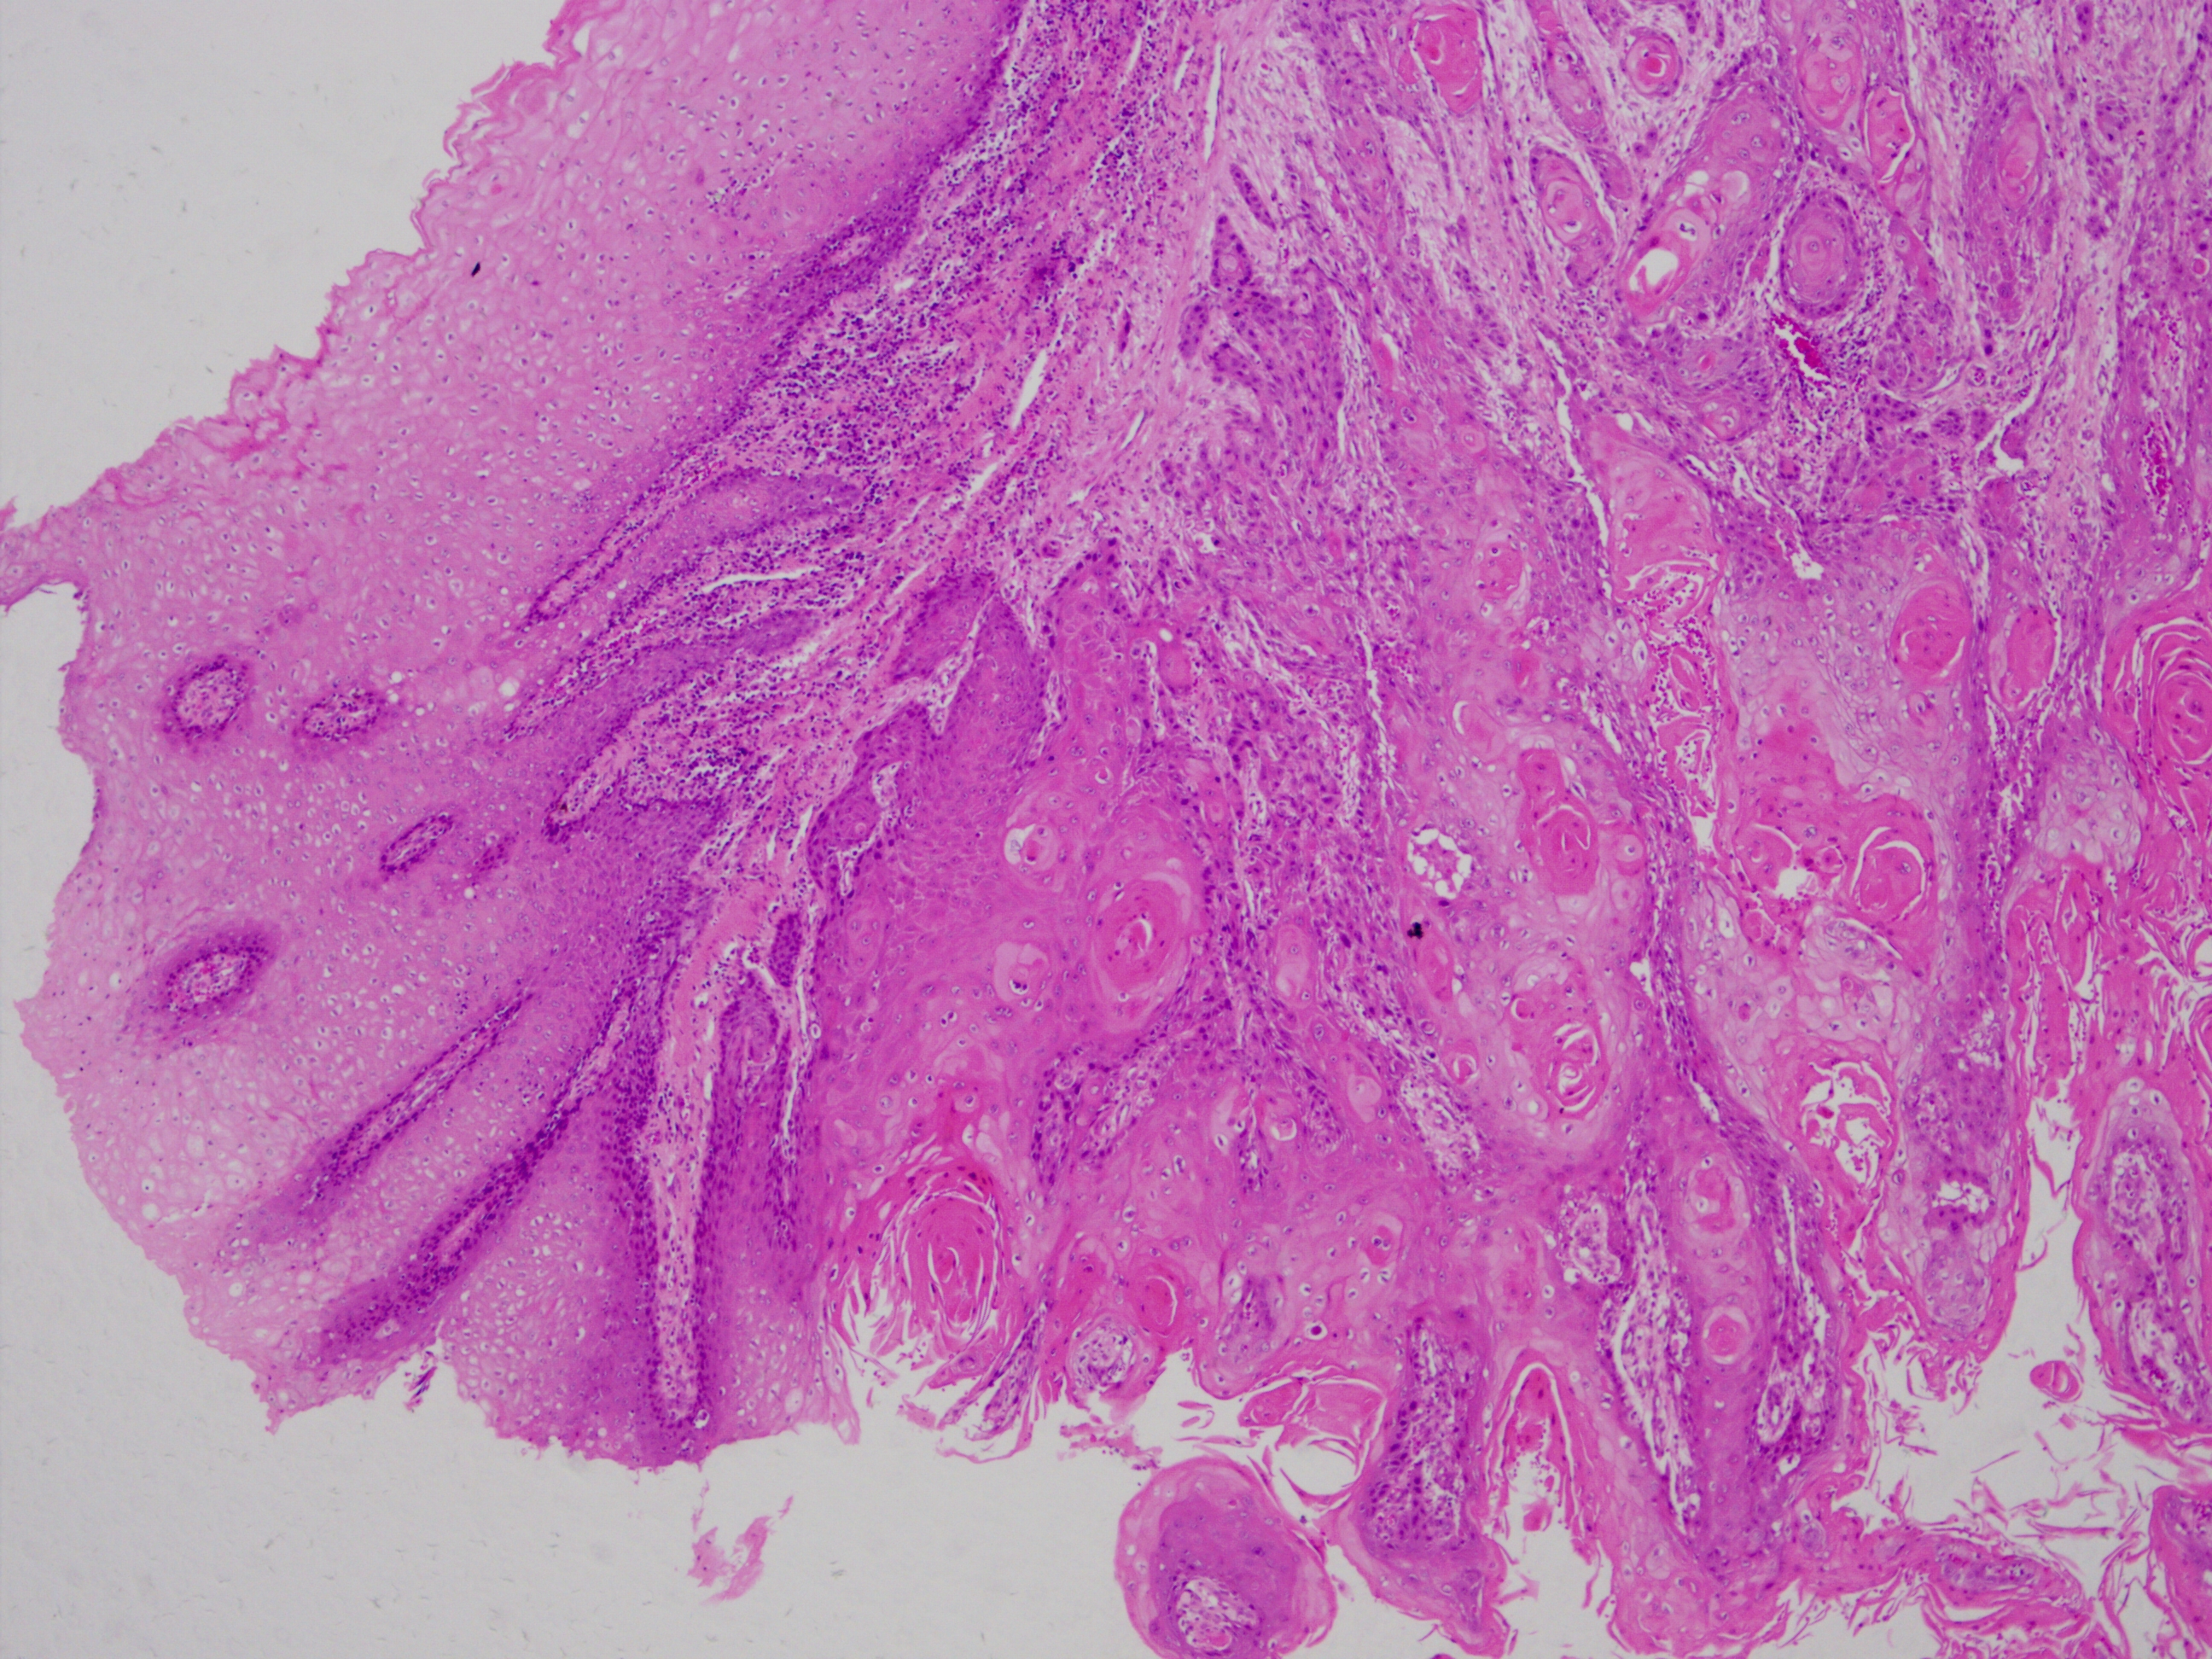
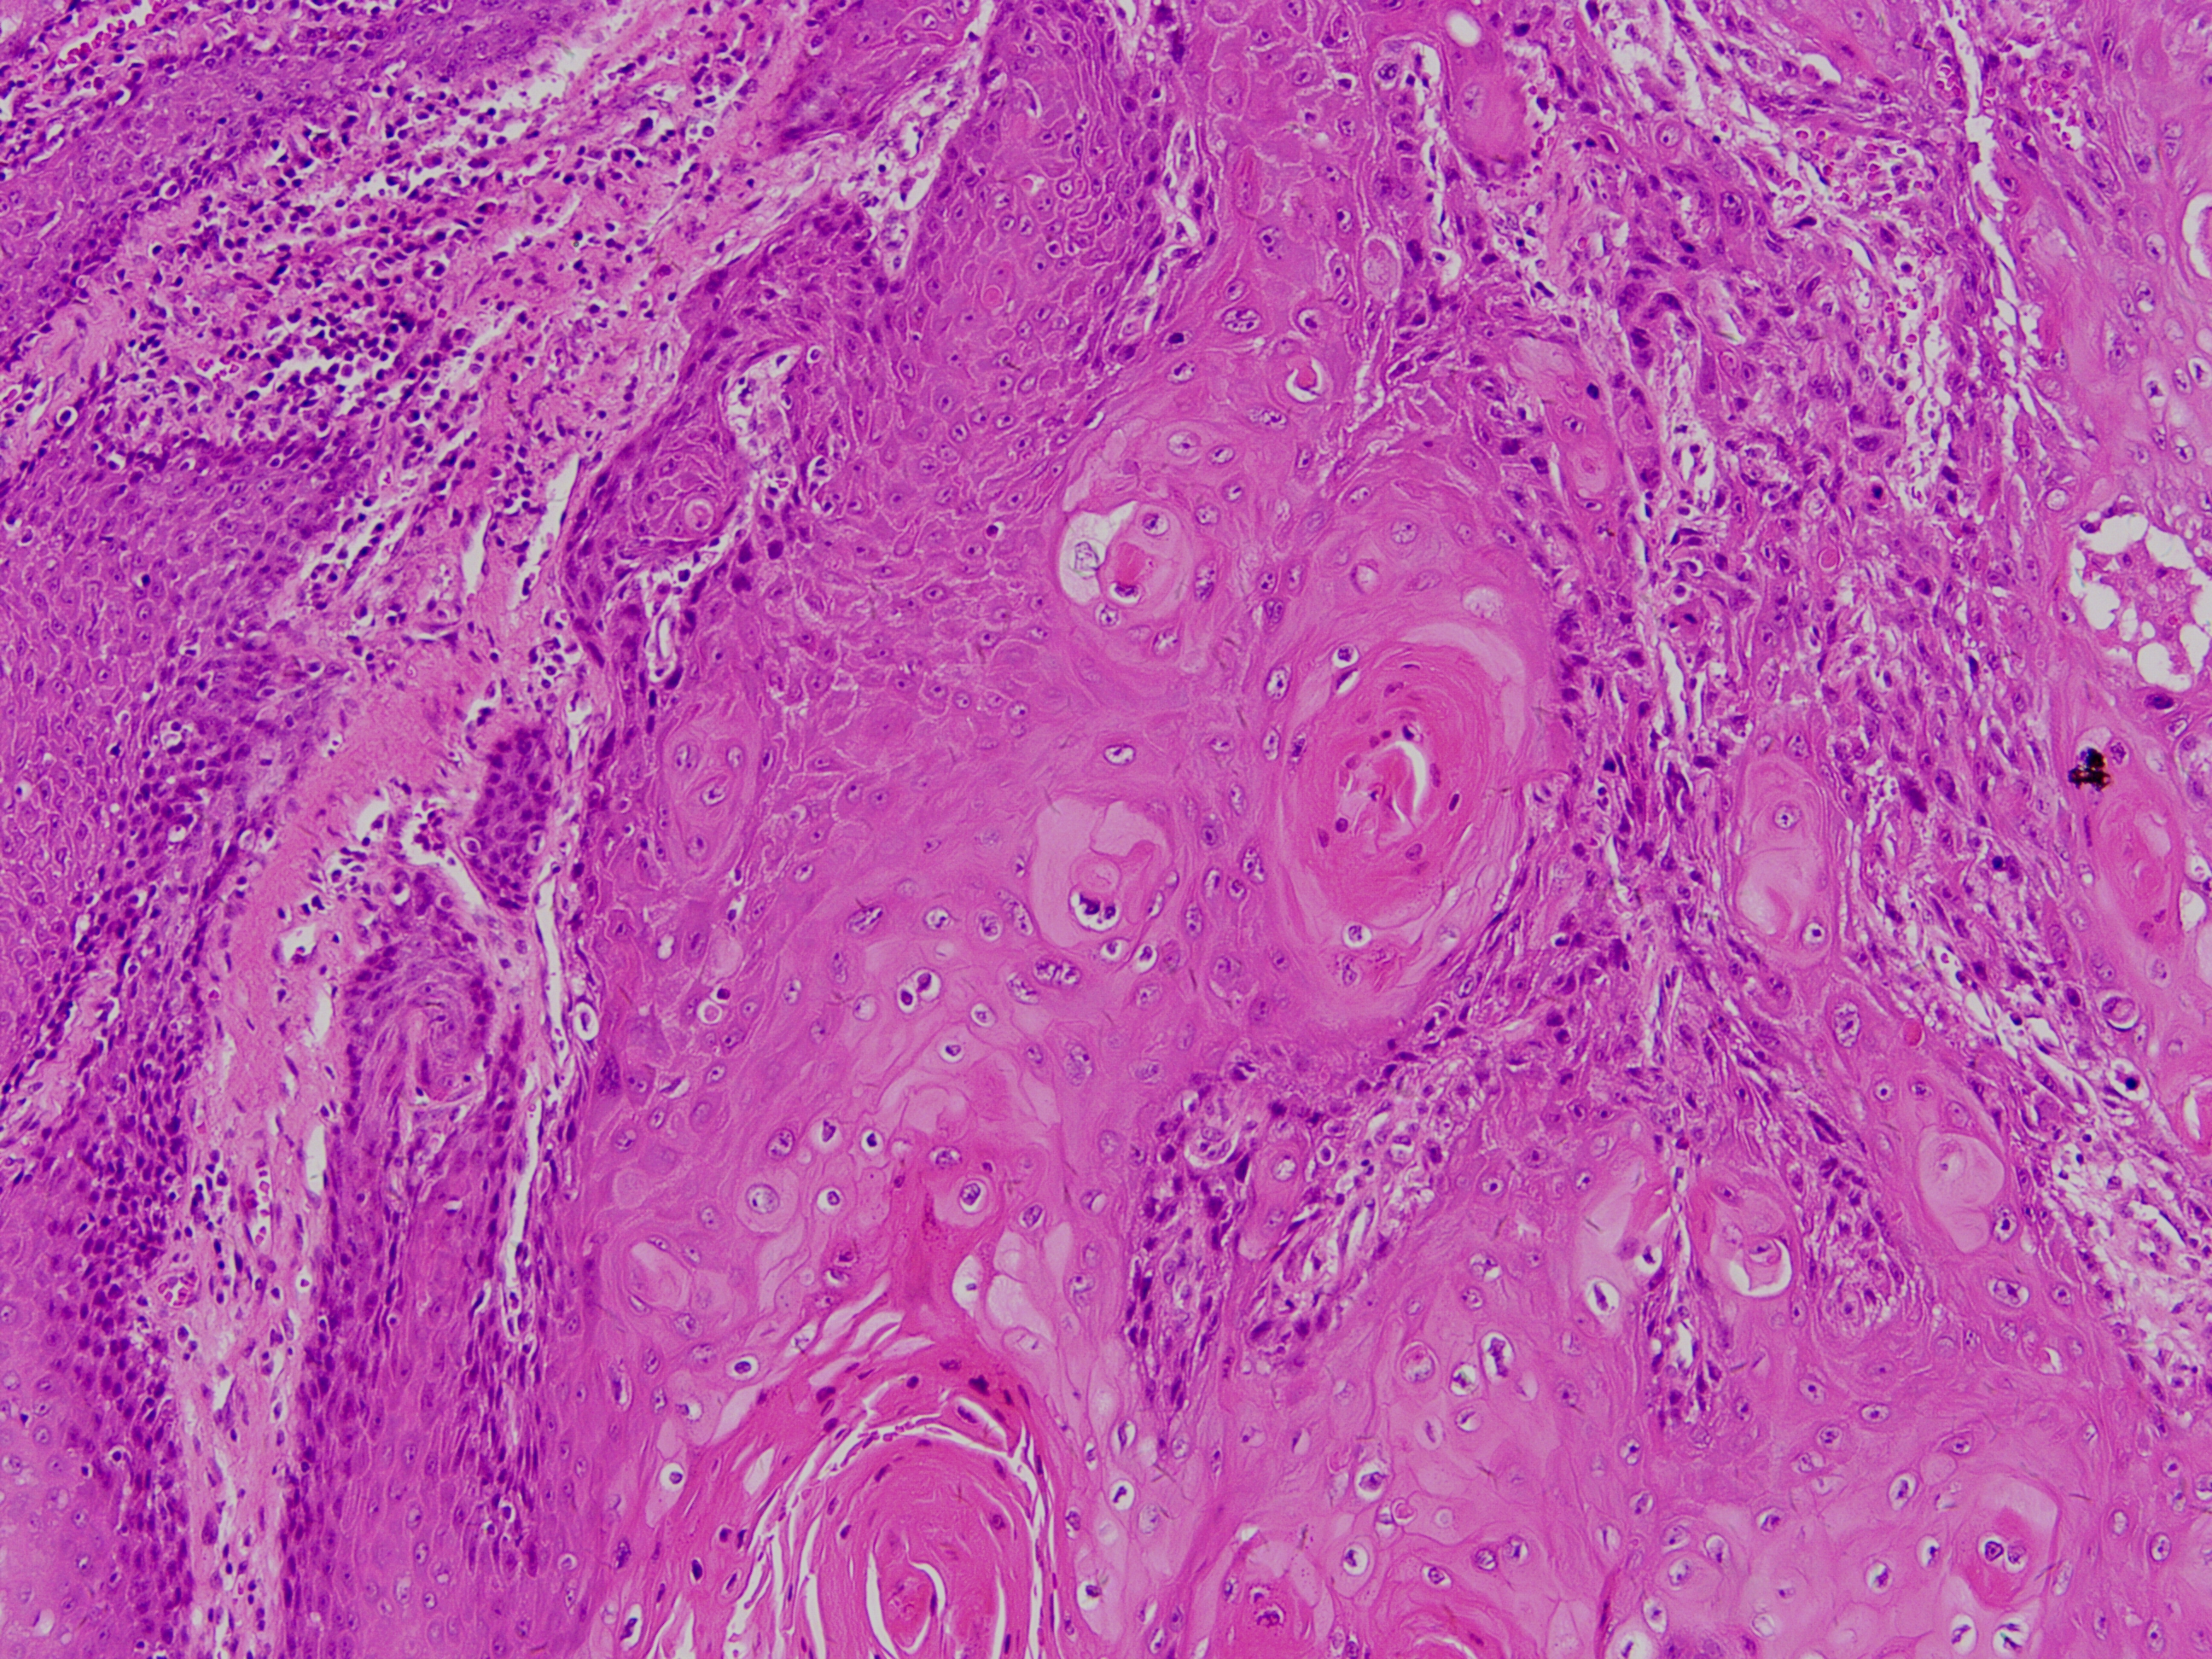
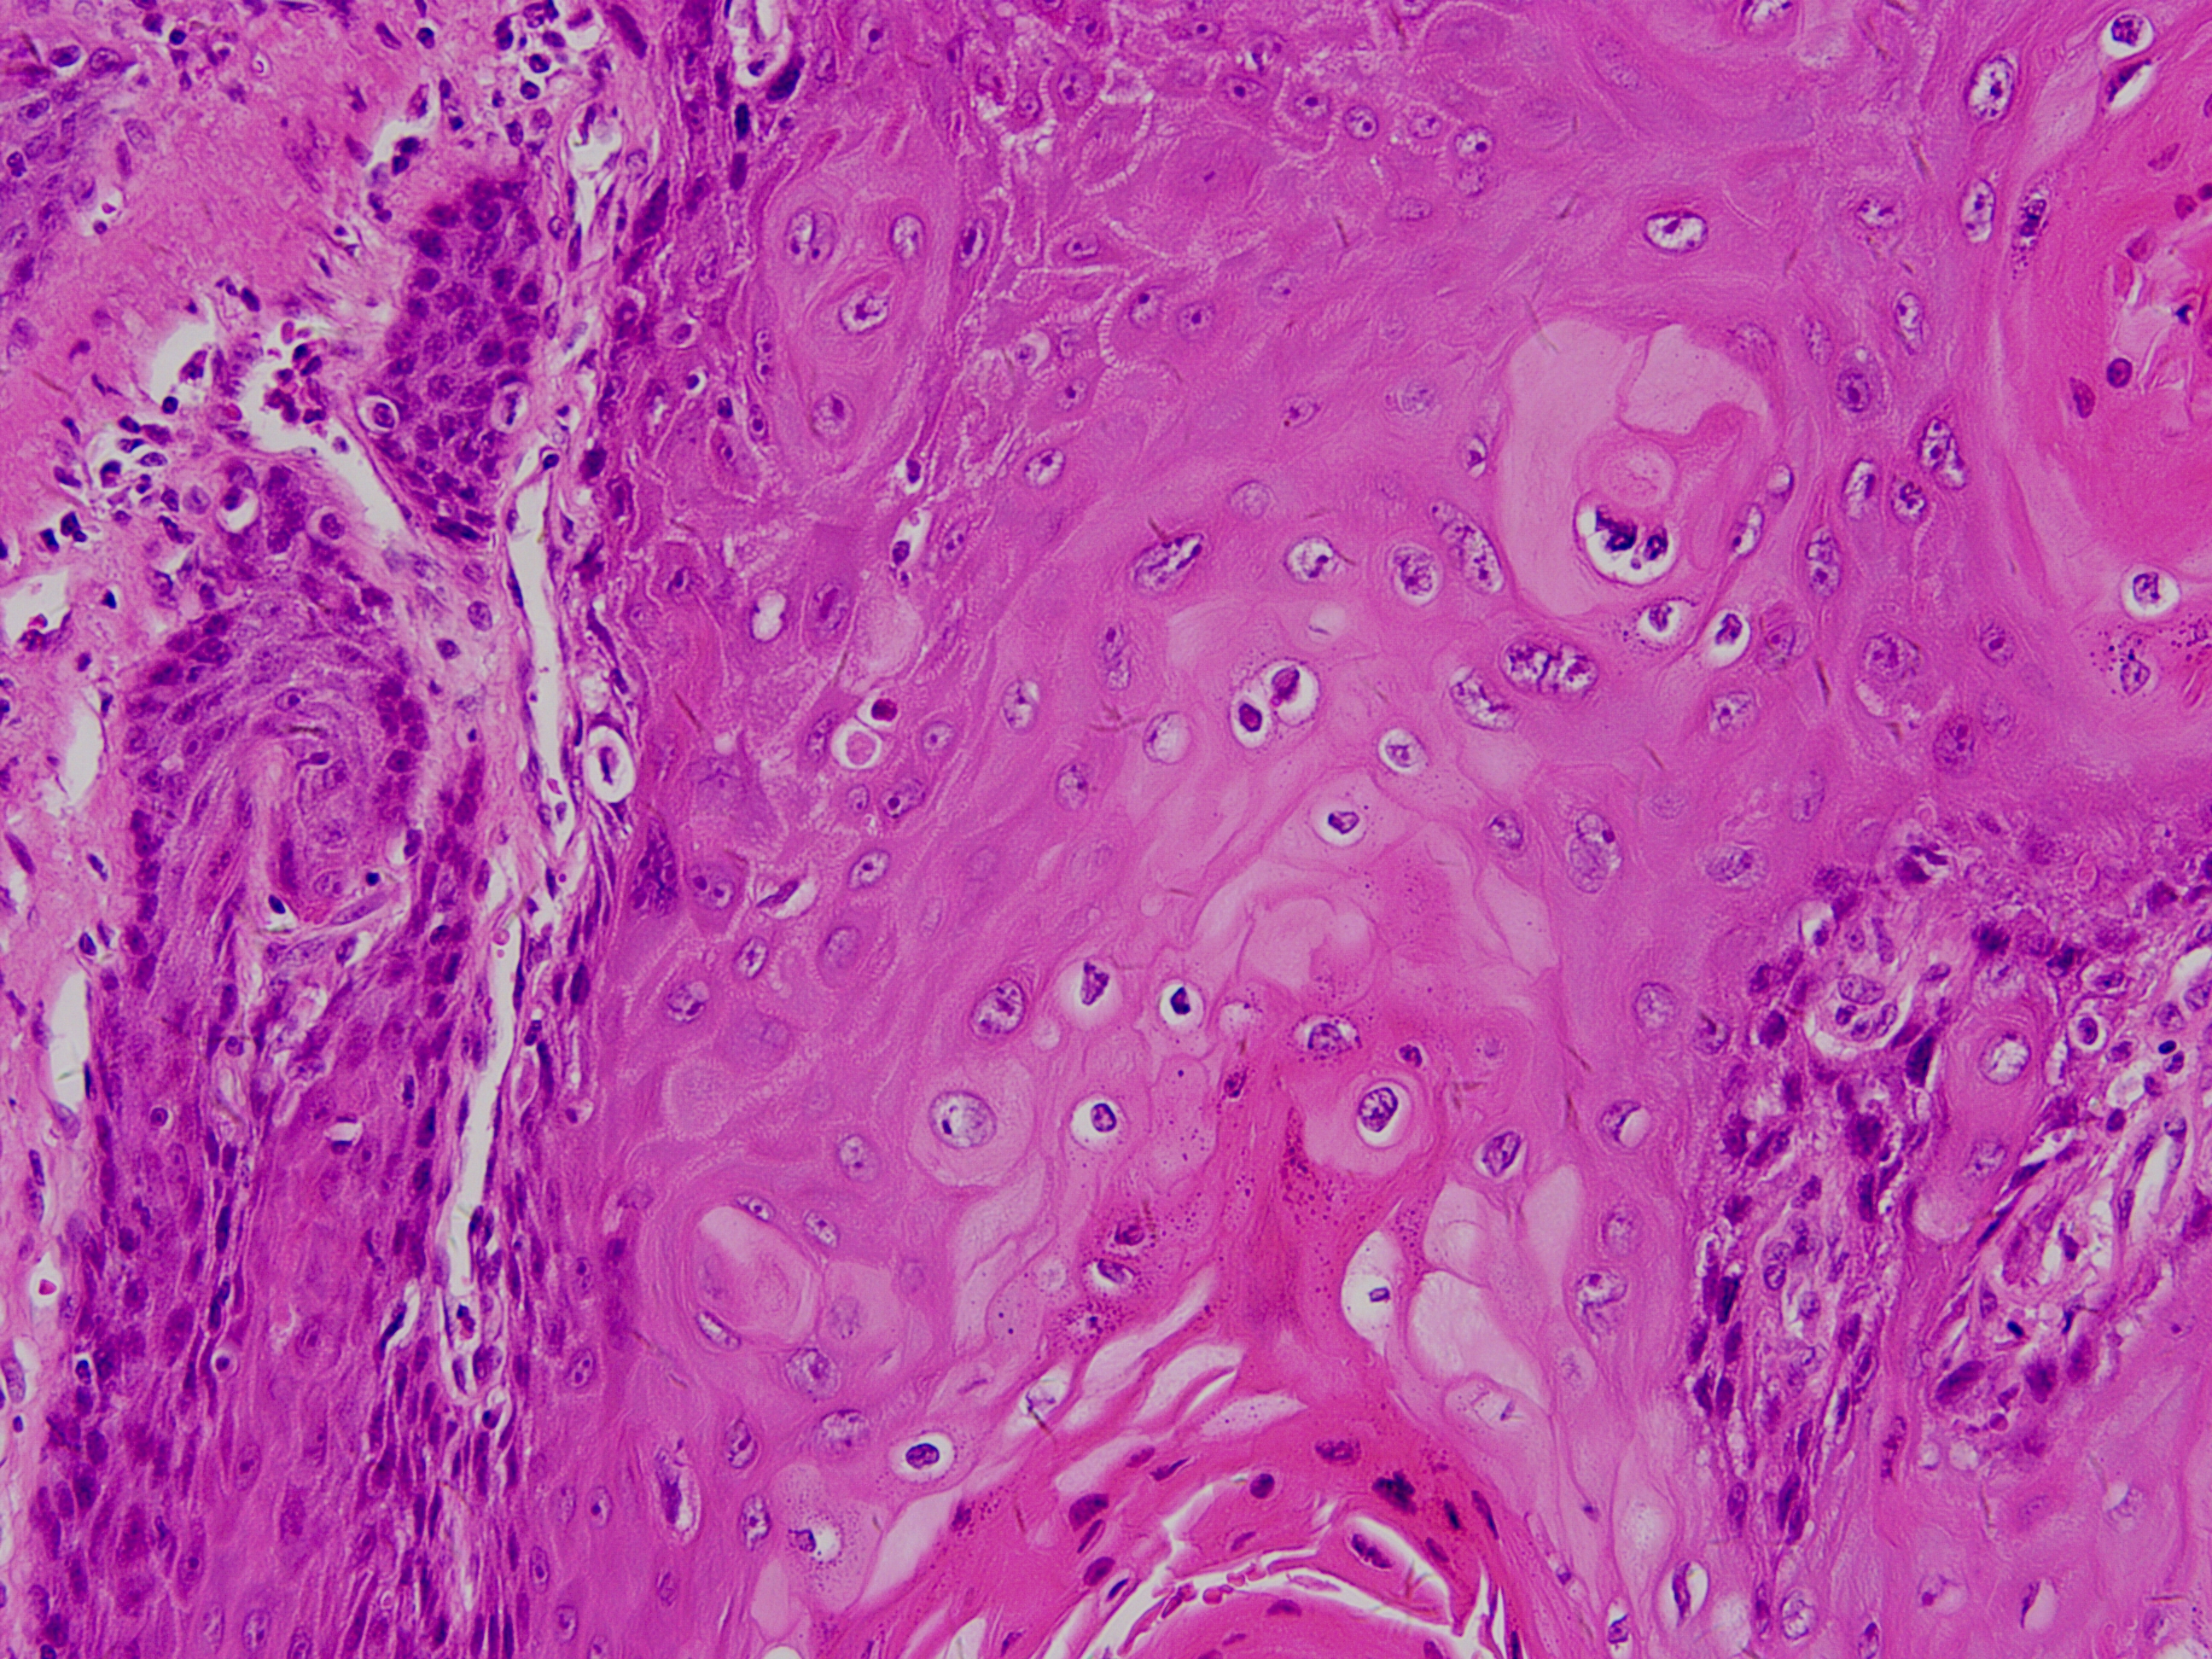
Hematoxylin and eosin section from the gingiva or jaw, with the lesion photographed through the microscope at ×40, ×100 and ×200, in that order.
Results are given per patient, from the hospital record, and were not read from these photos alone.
The patient's tumor was reported as squamous cell carcinoma (SCC), moderately differentiated. The record does not list perineural invasion, vascular invasion or lymph node metastasis. The resection margin was clear of tumor.